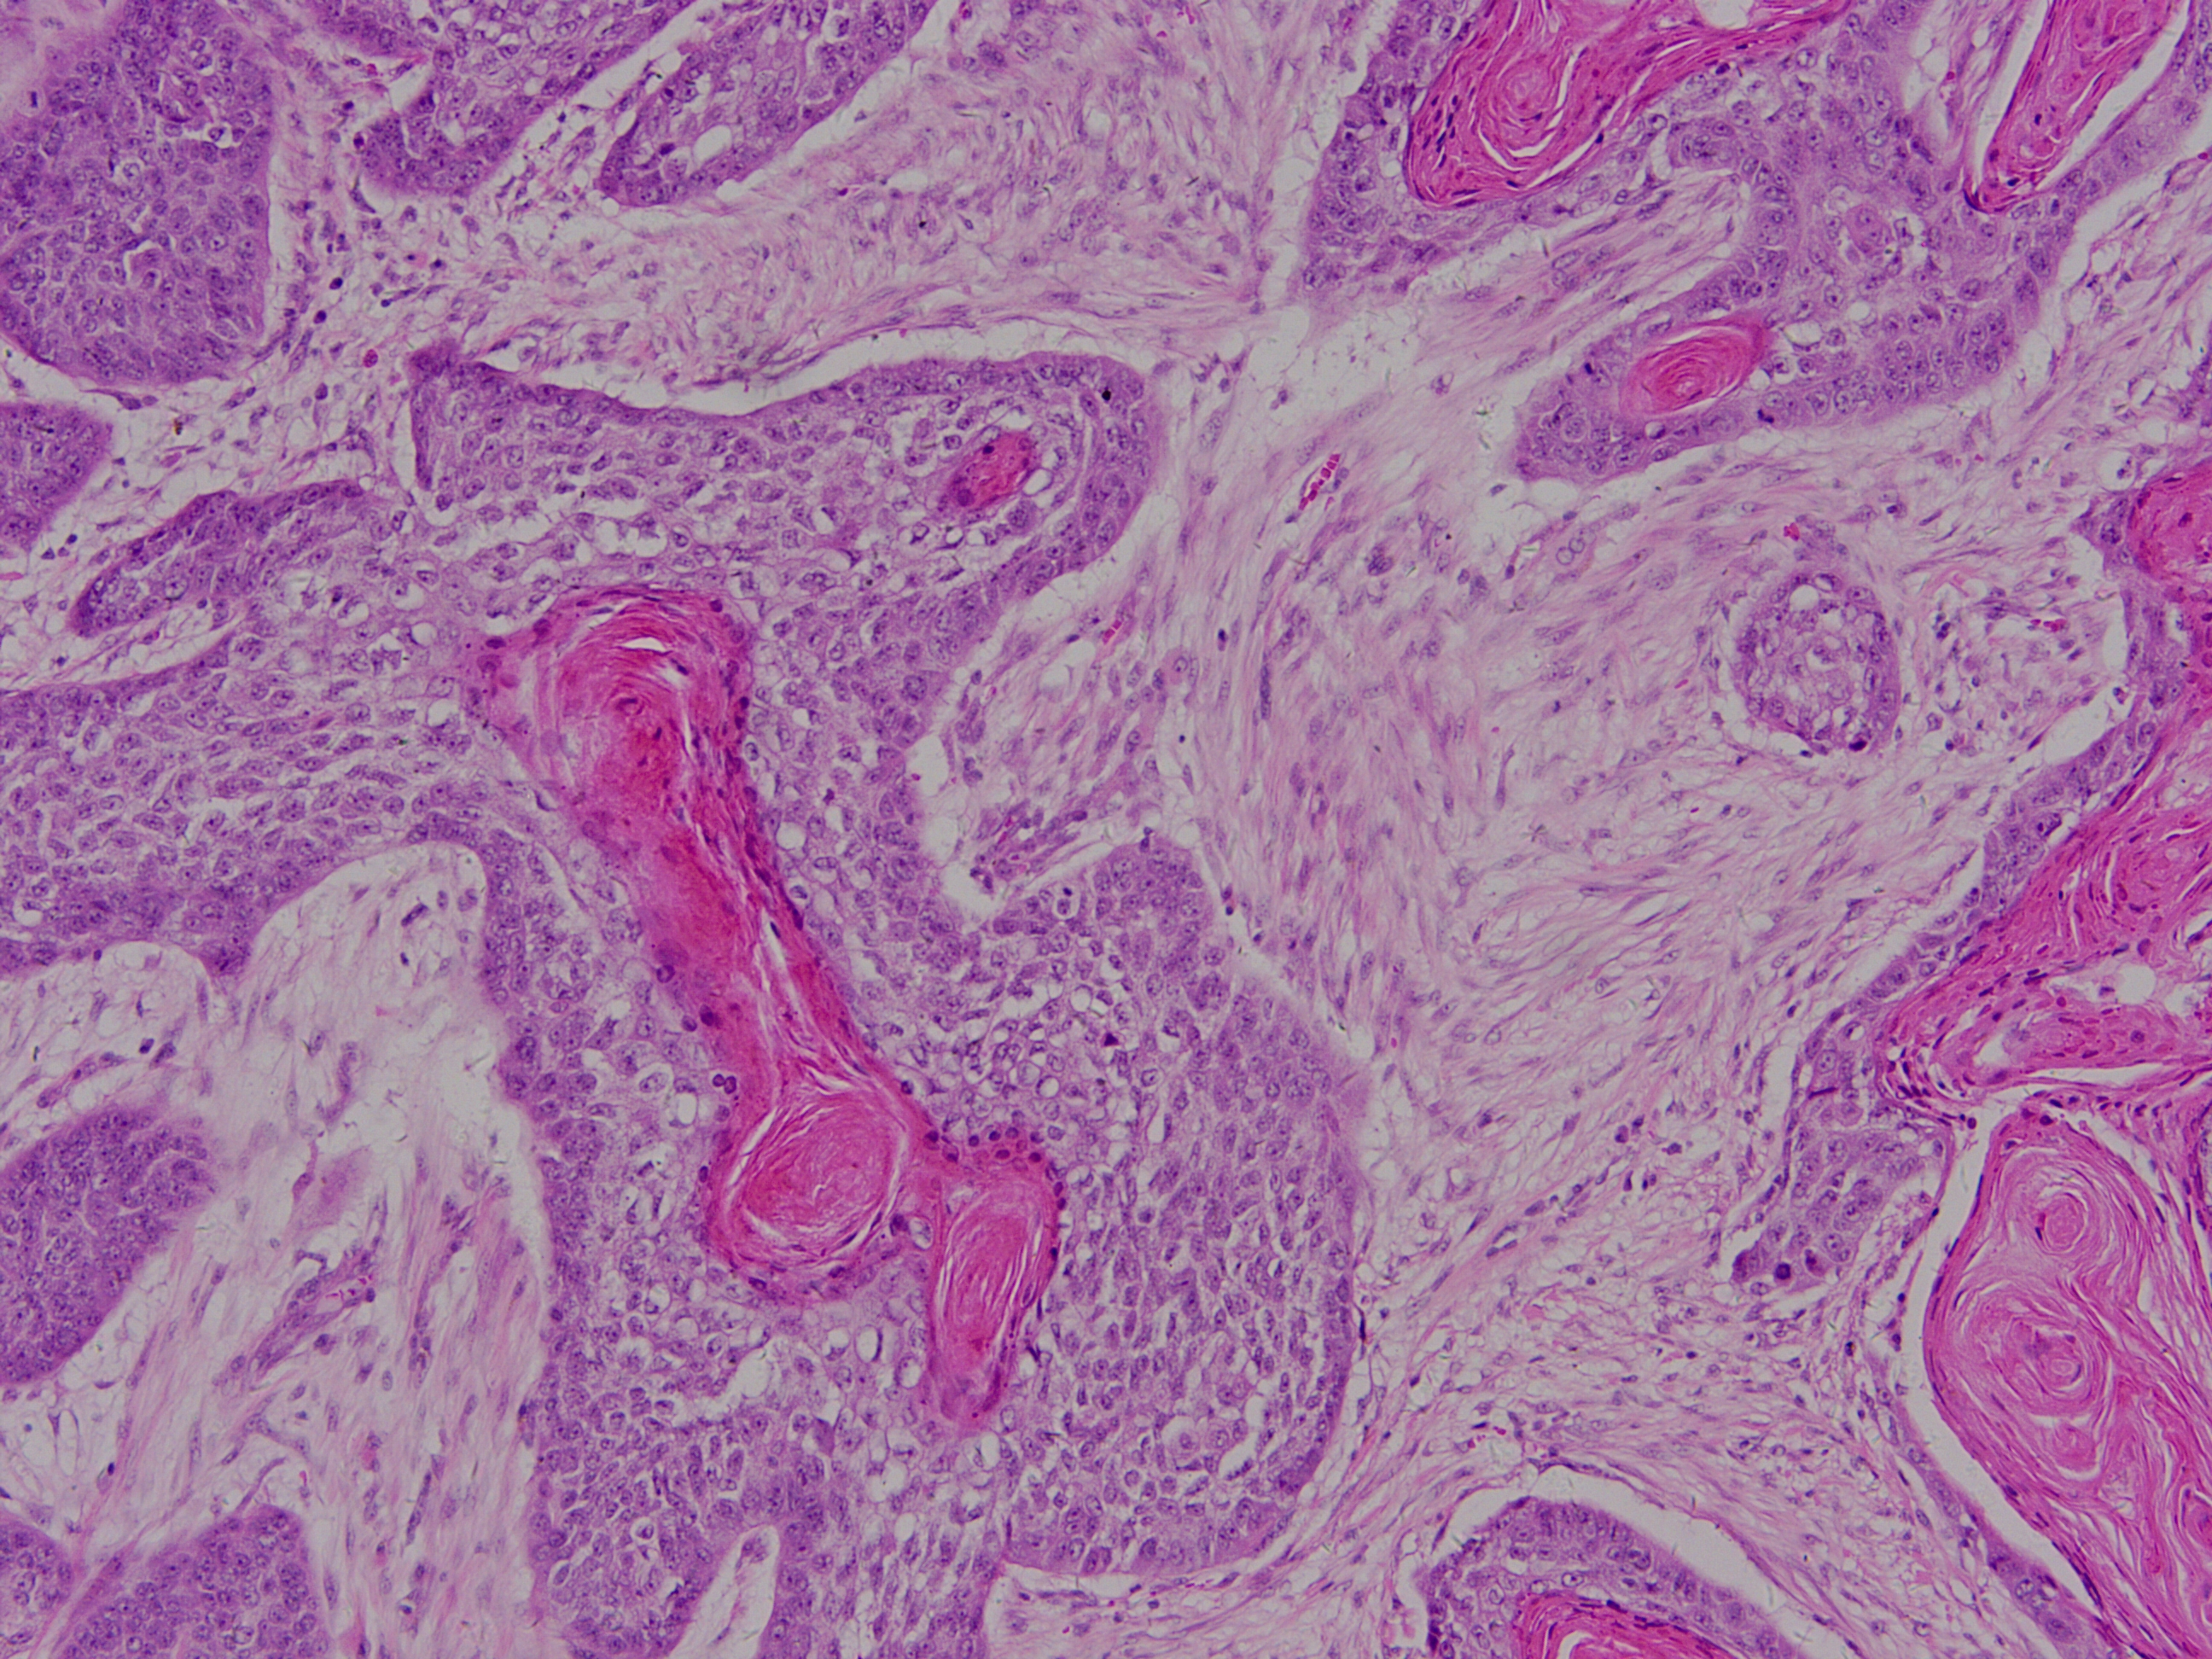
Figure 1. H&E, total magnification 100×.
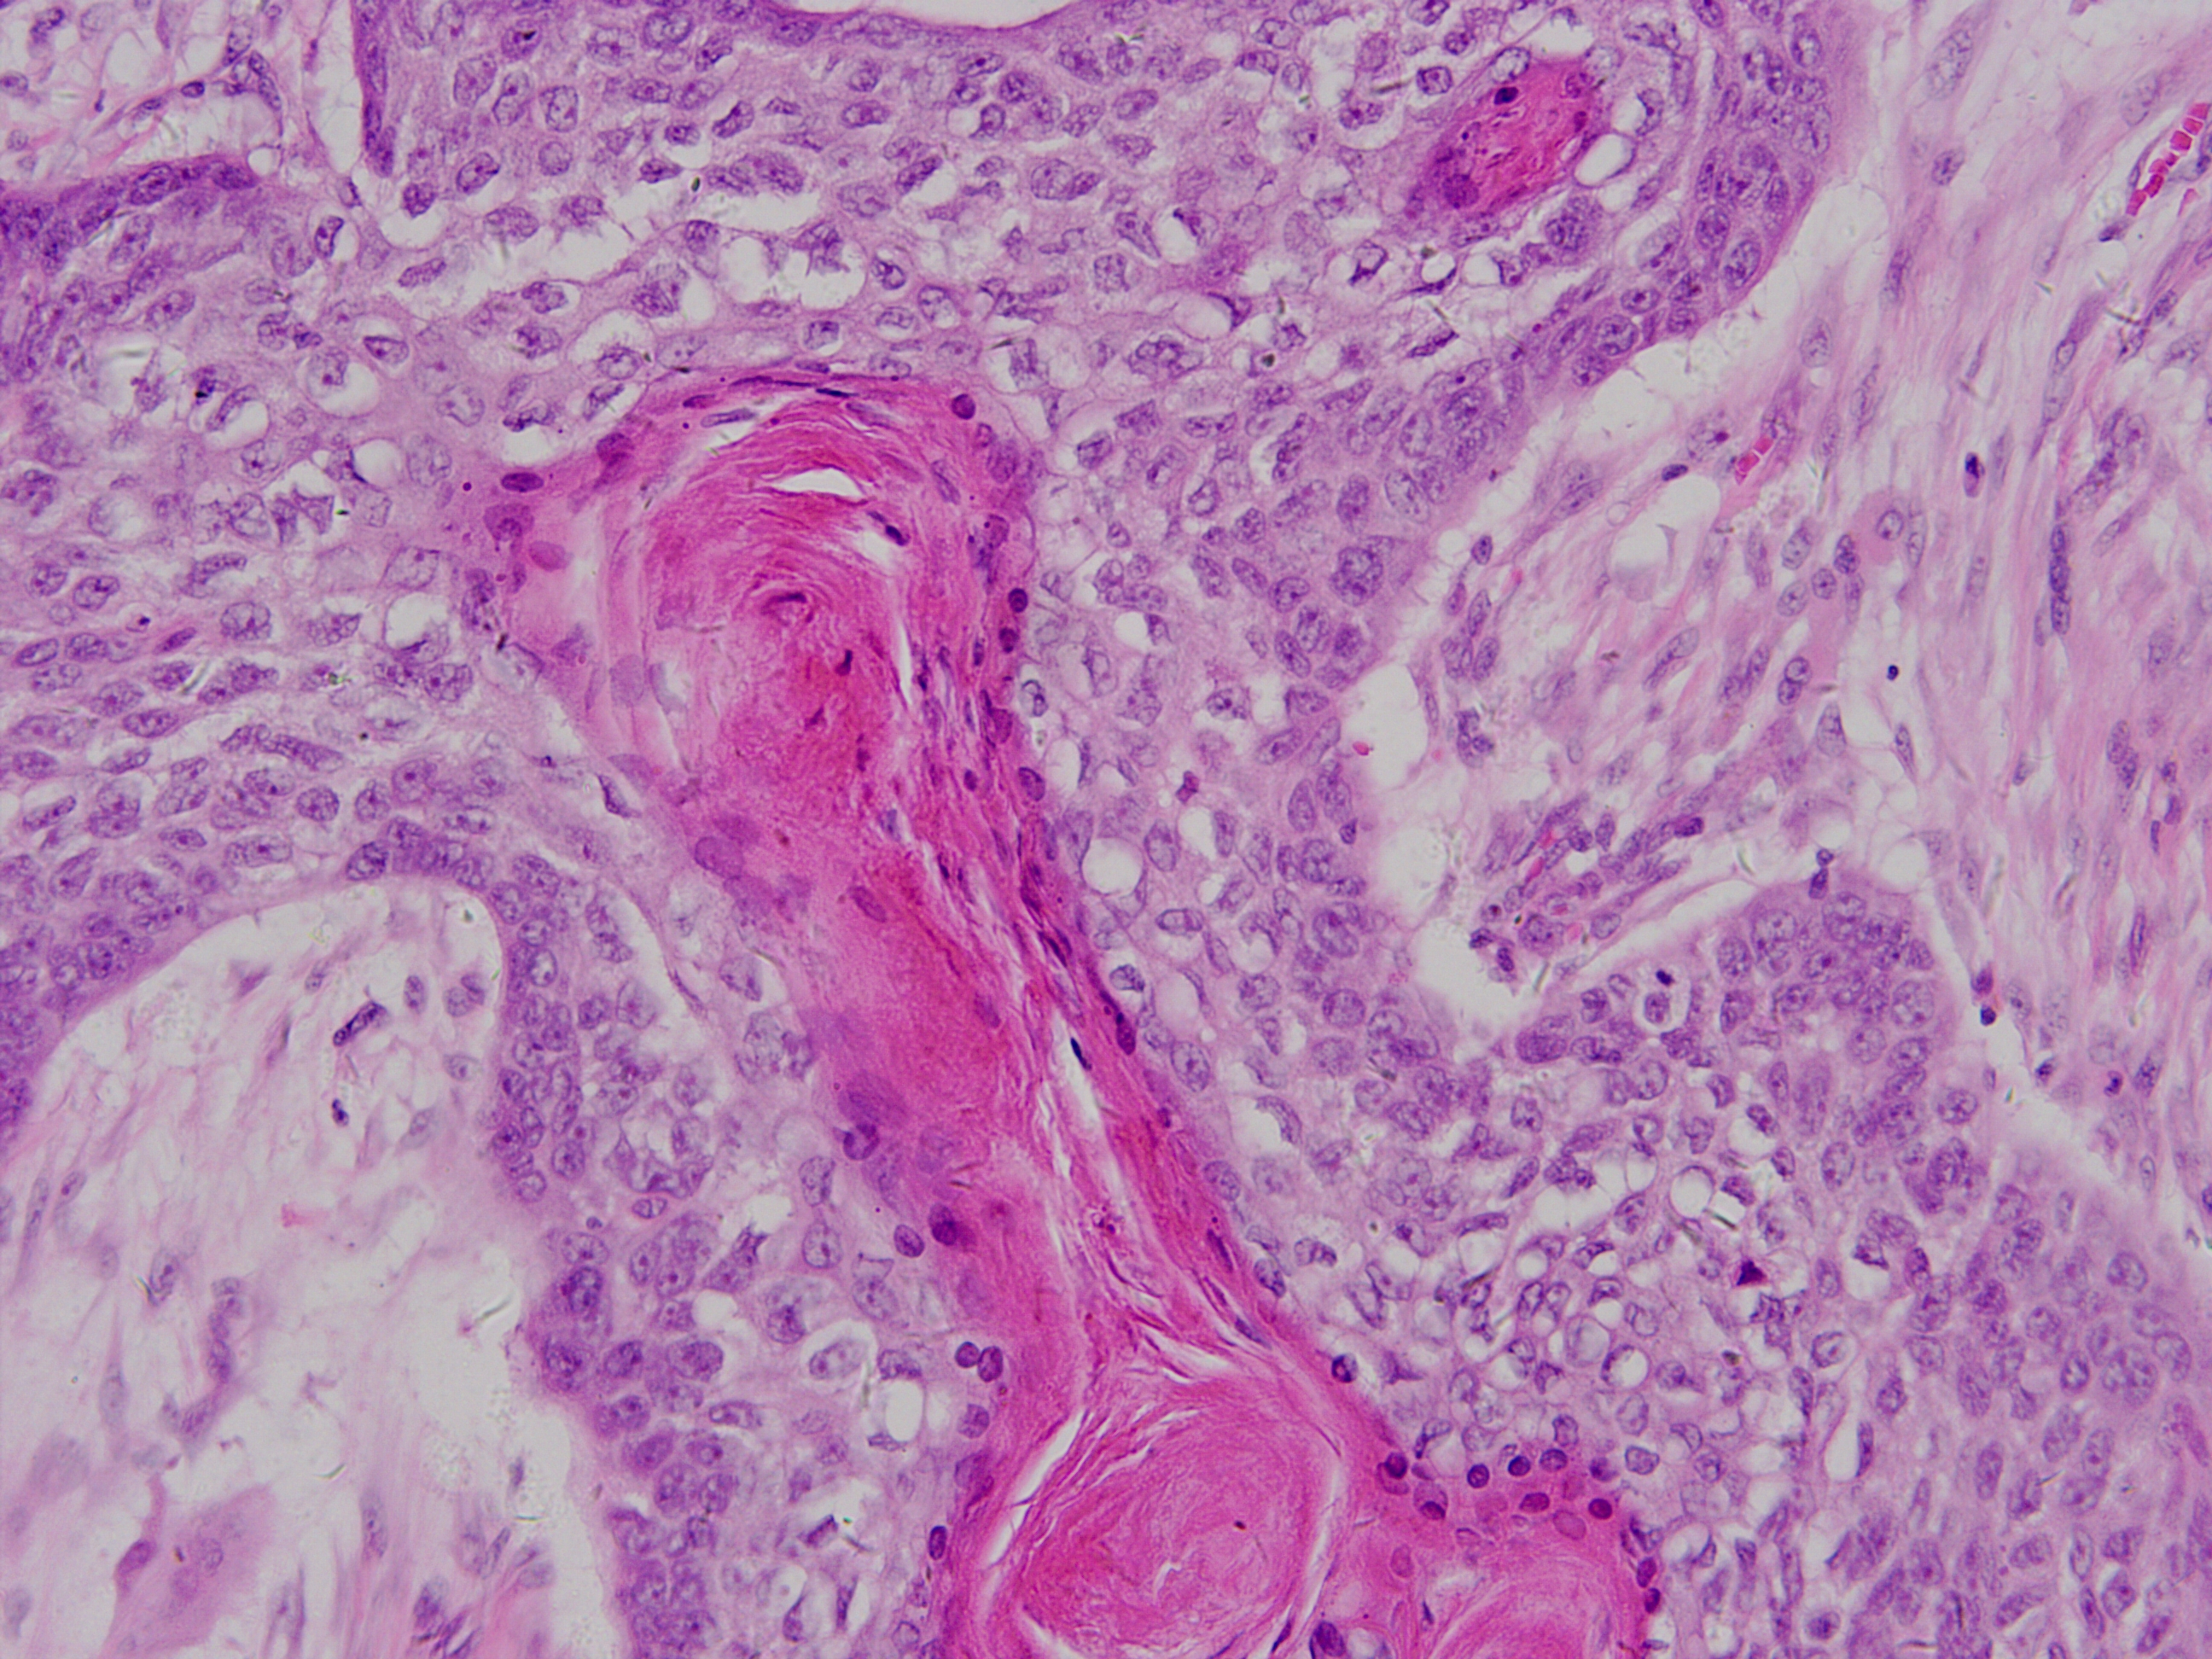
Figure 2. H&E, total magnification 200×.
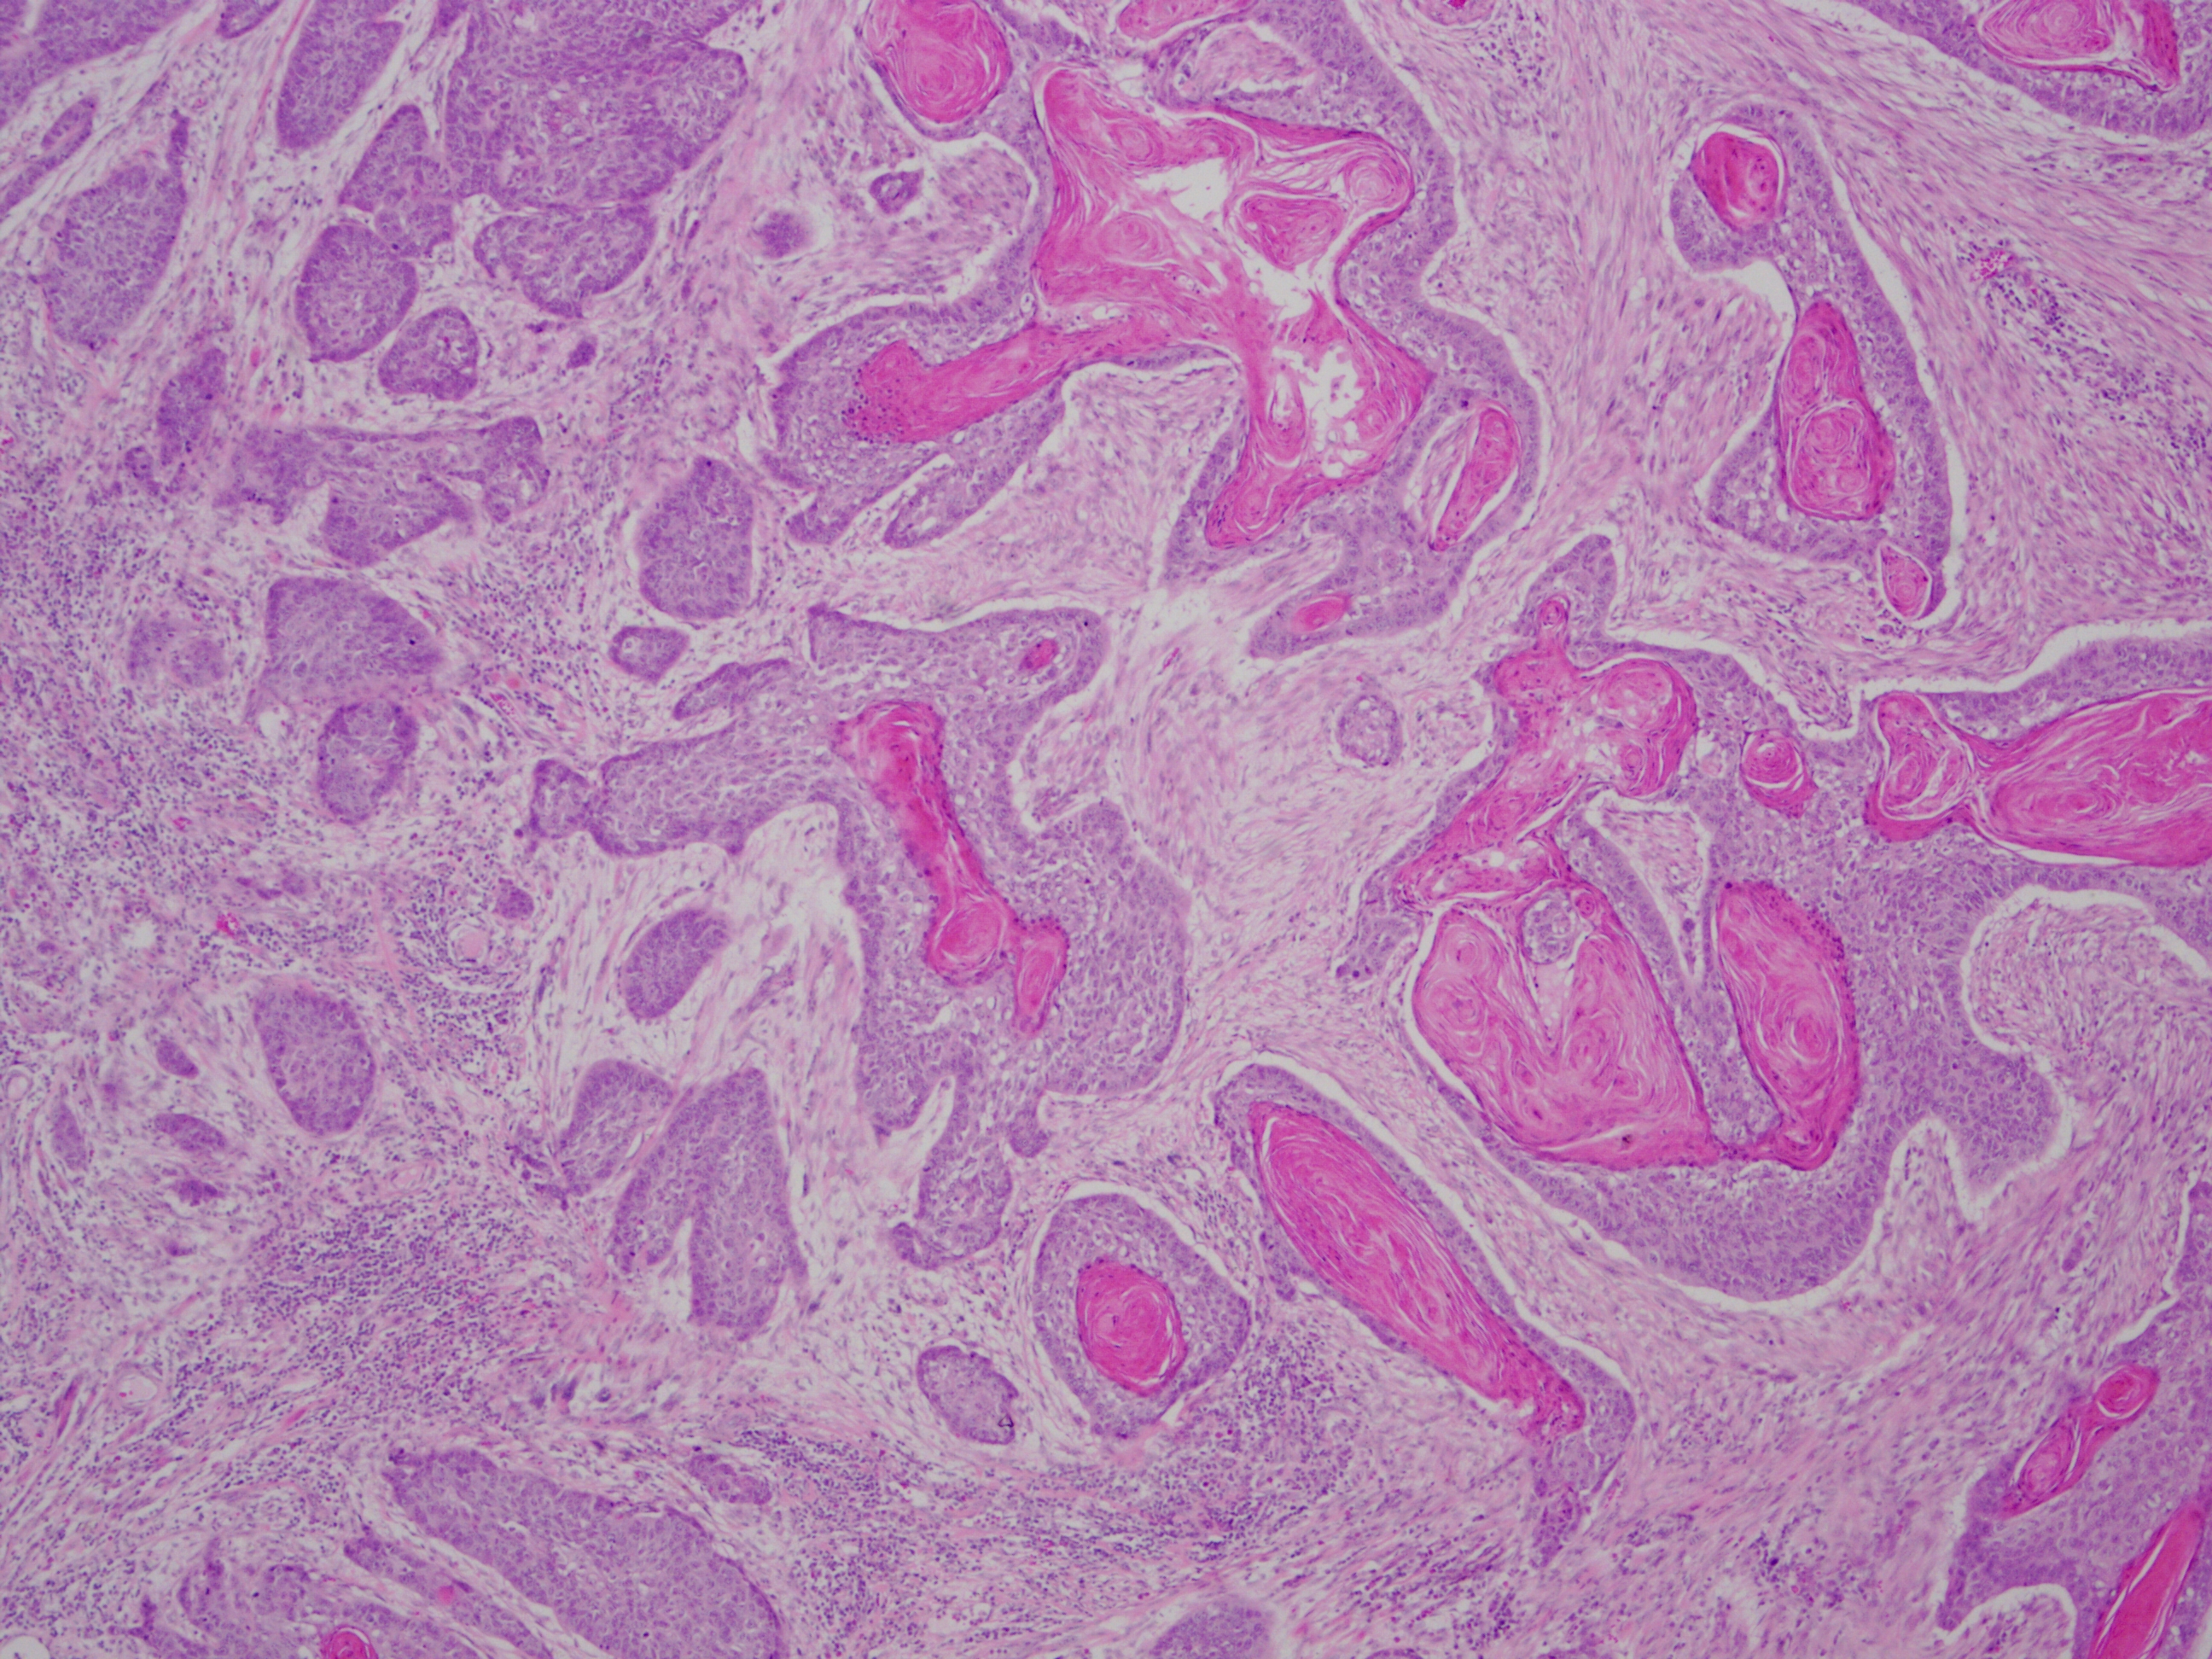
Figure 3. H&E, total magnification 40×.
Light microscopy, hematoxylin and eosin stain, tissue from the tongue. In view is the center of the lesion.
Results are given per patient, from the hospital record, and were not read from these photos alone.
The tumor was diagnosed as moderately differentiated oral squamous cell carcinoma. The patient's record lists perineural invasion, vascular invasion and metastasis to head and neck lymph nodes. The resection margin was negative.